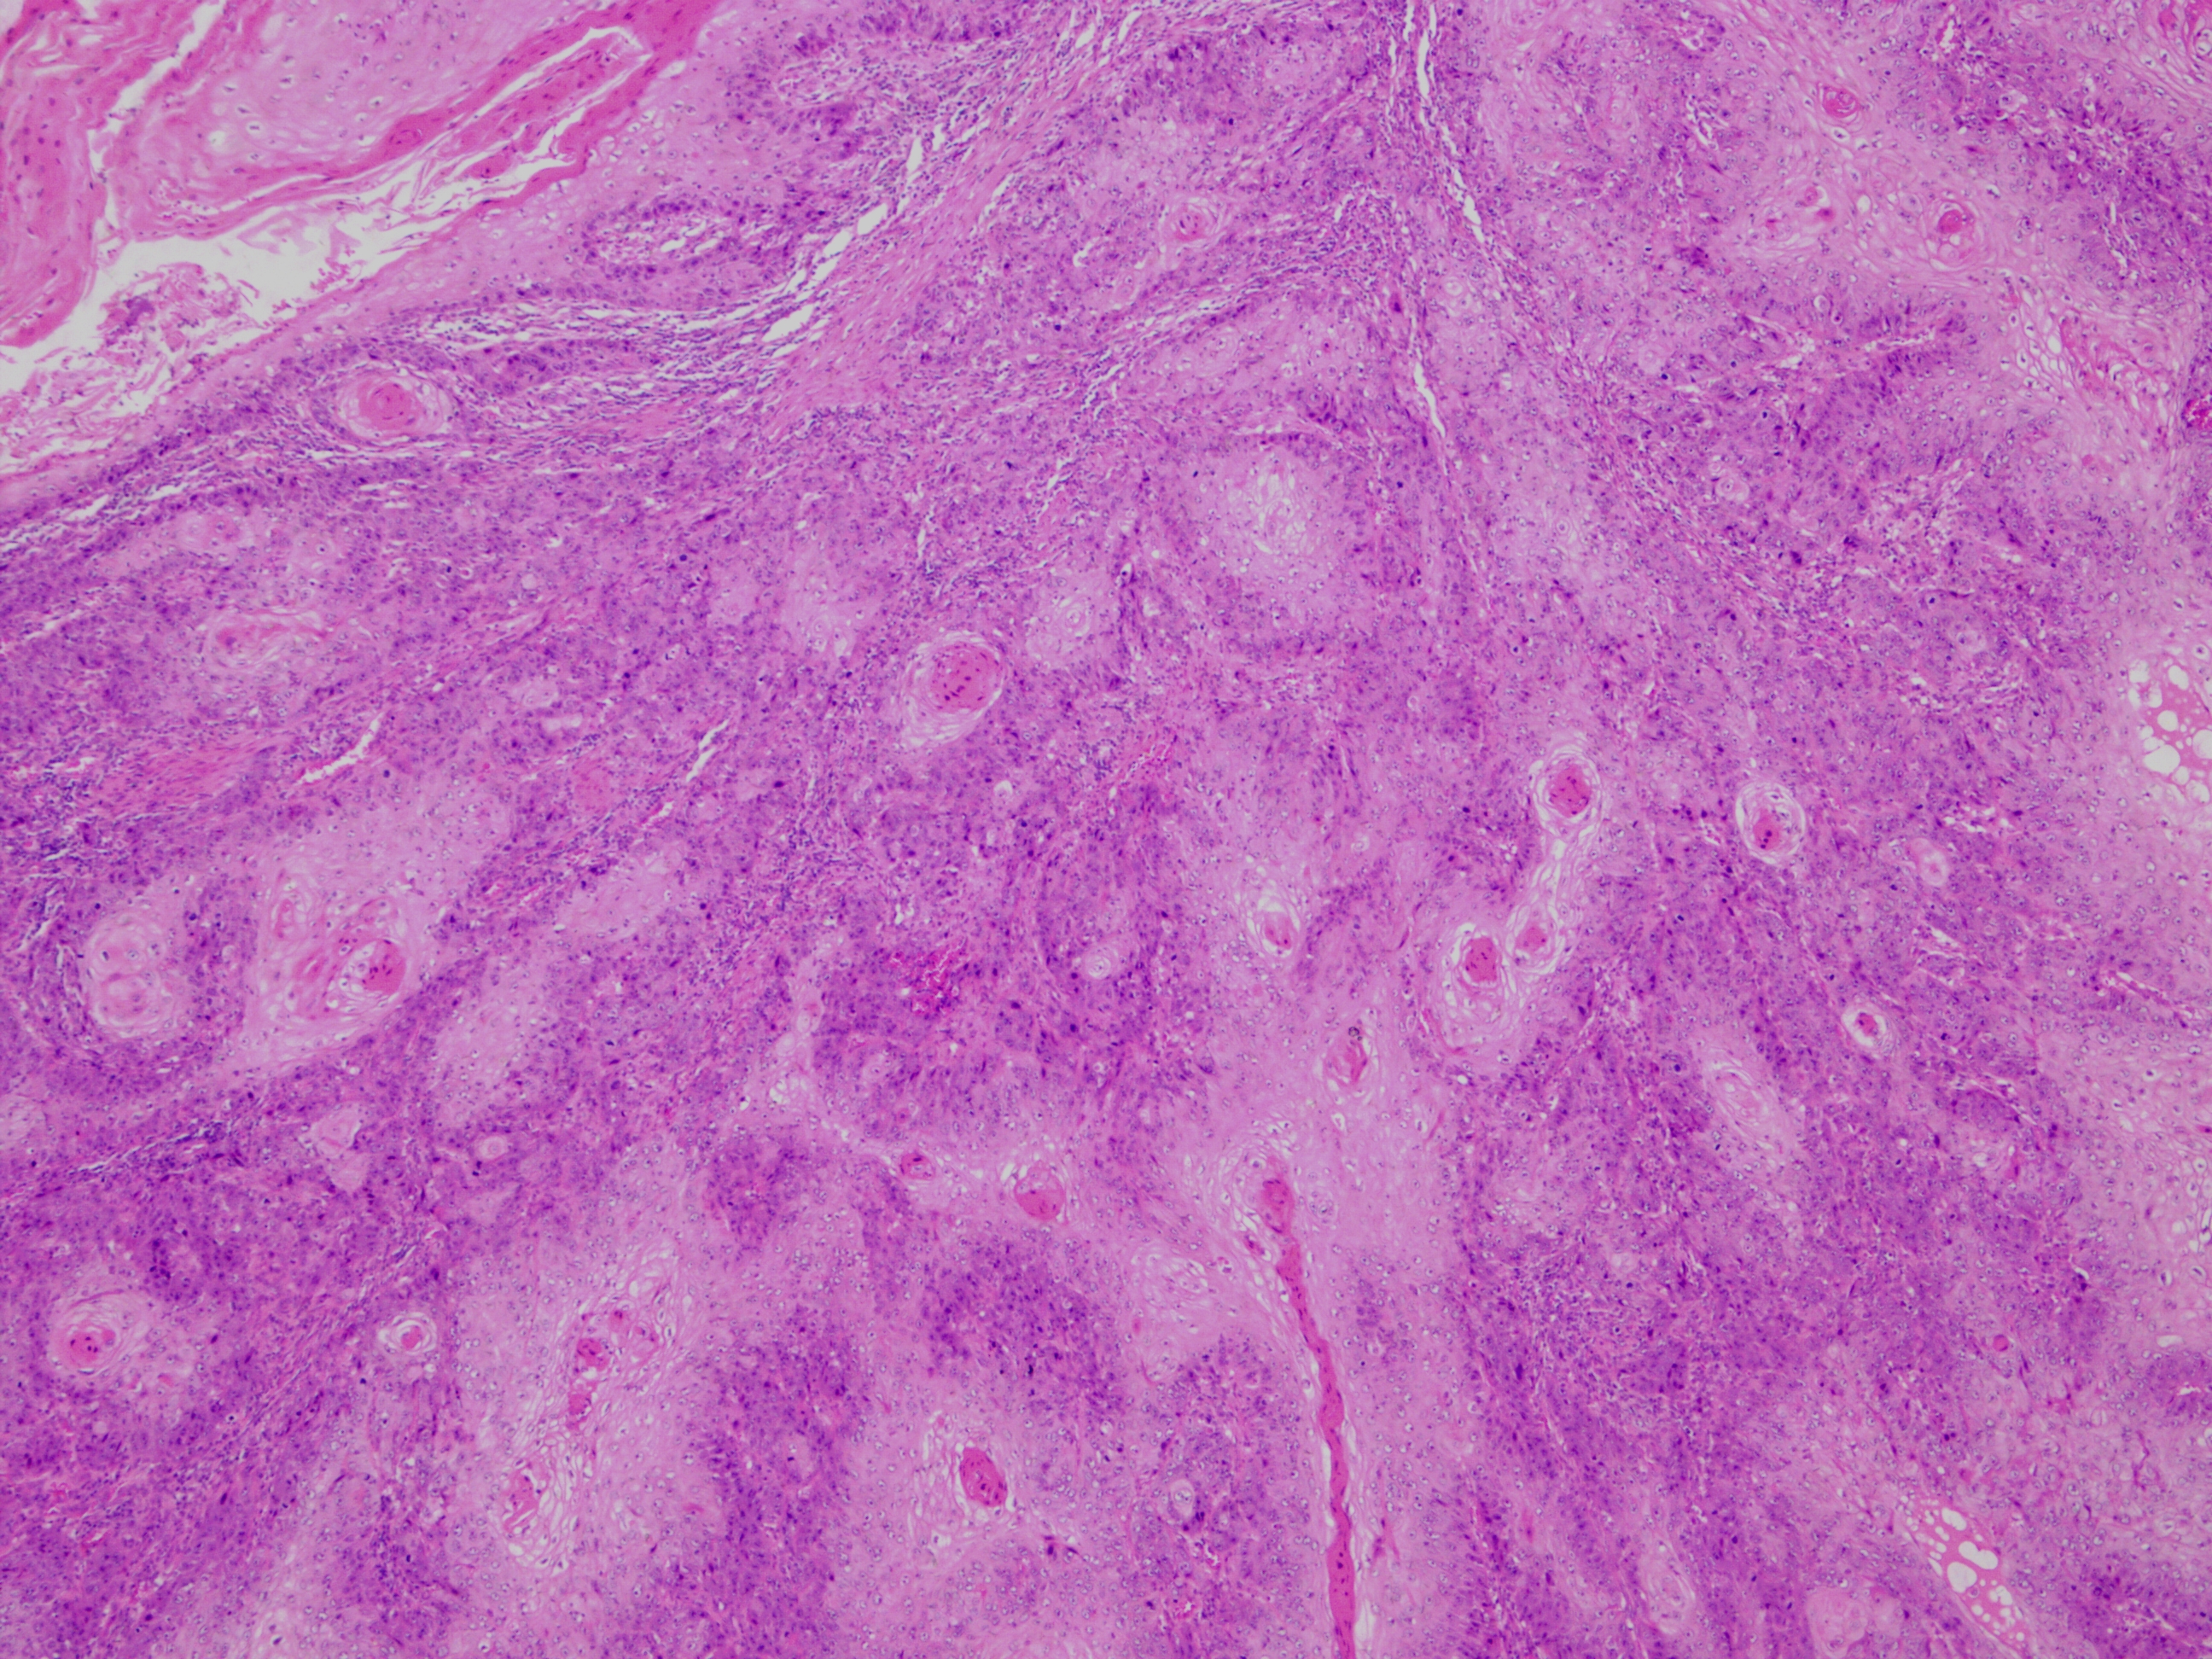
(H&E, original magnification ×40)
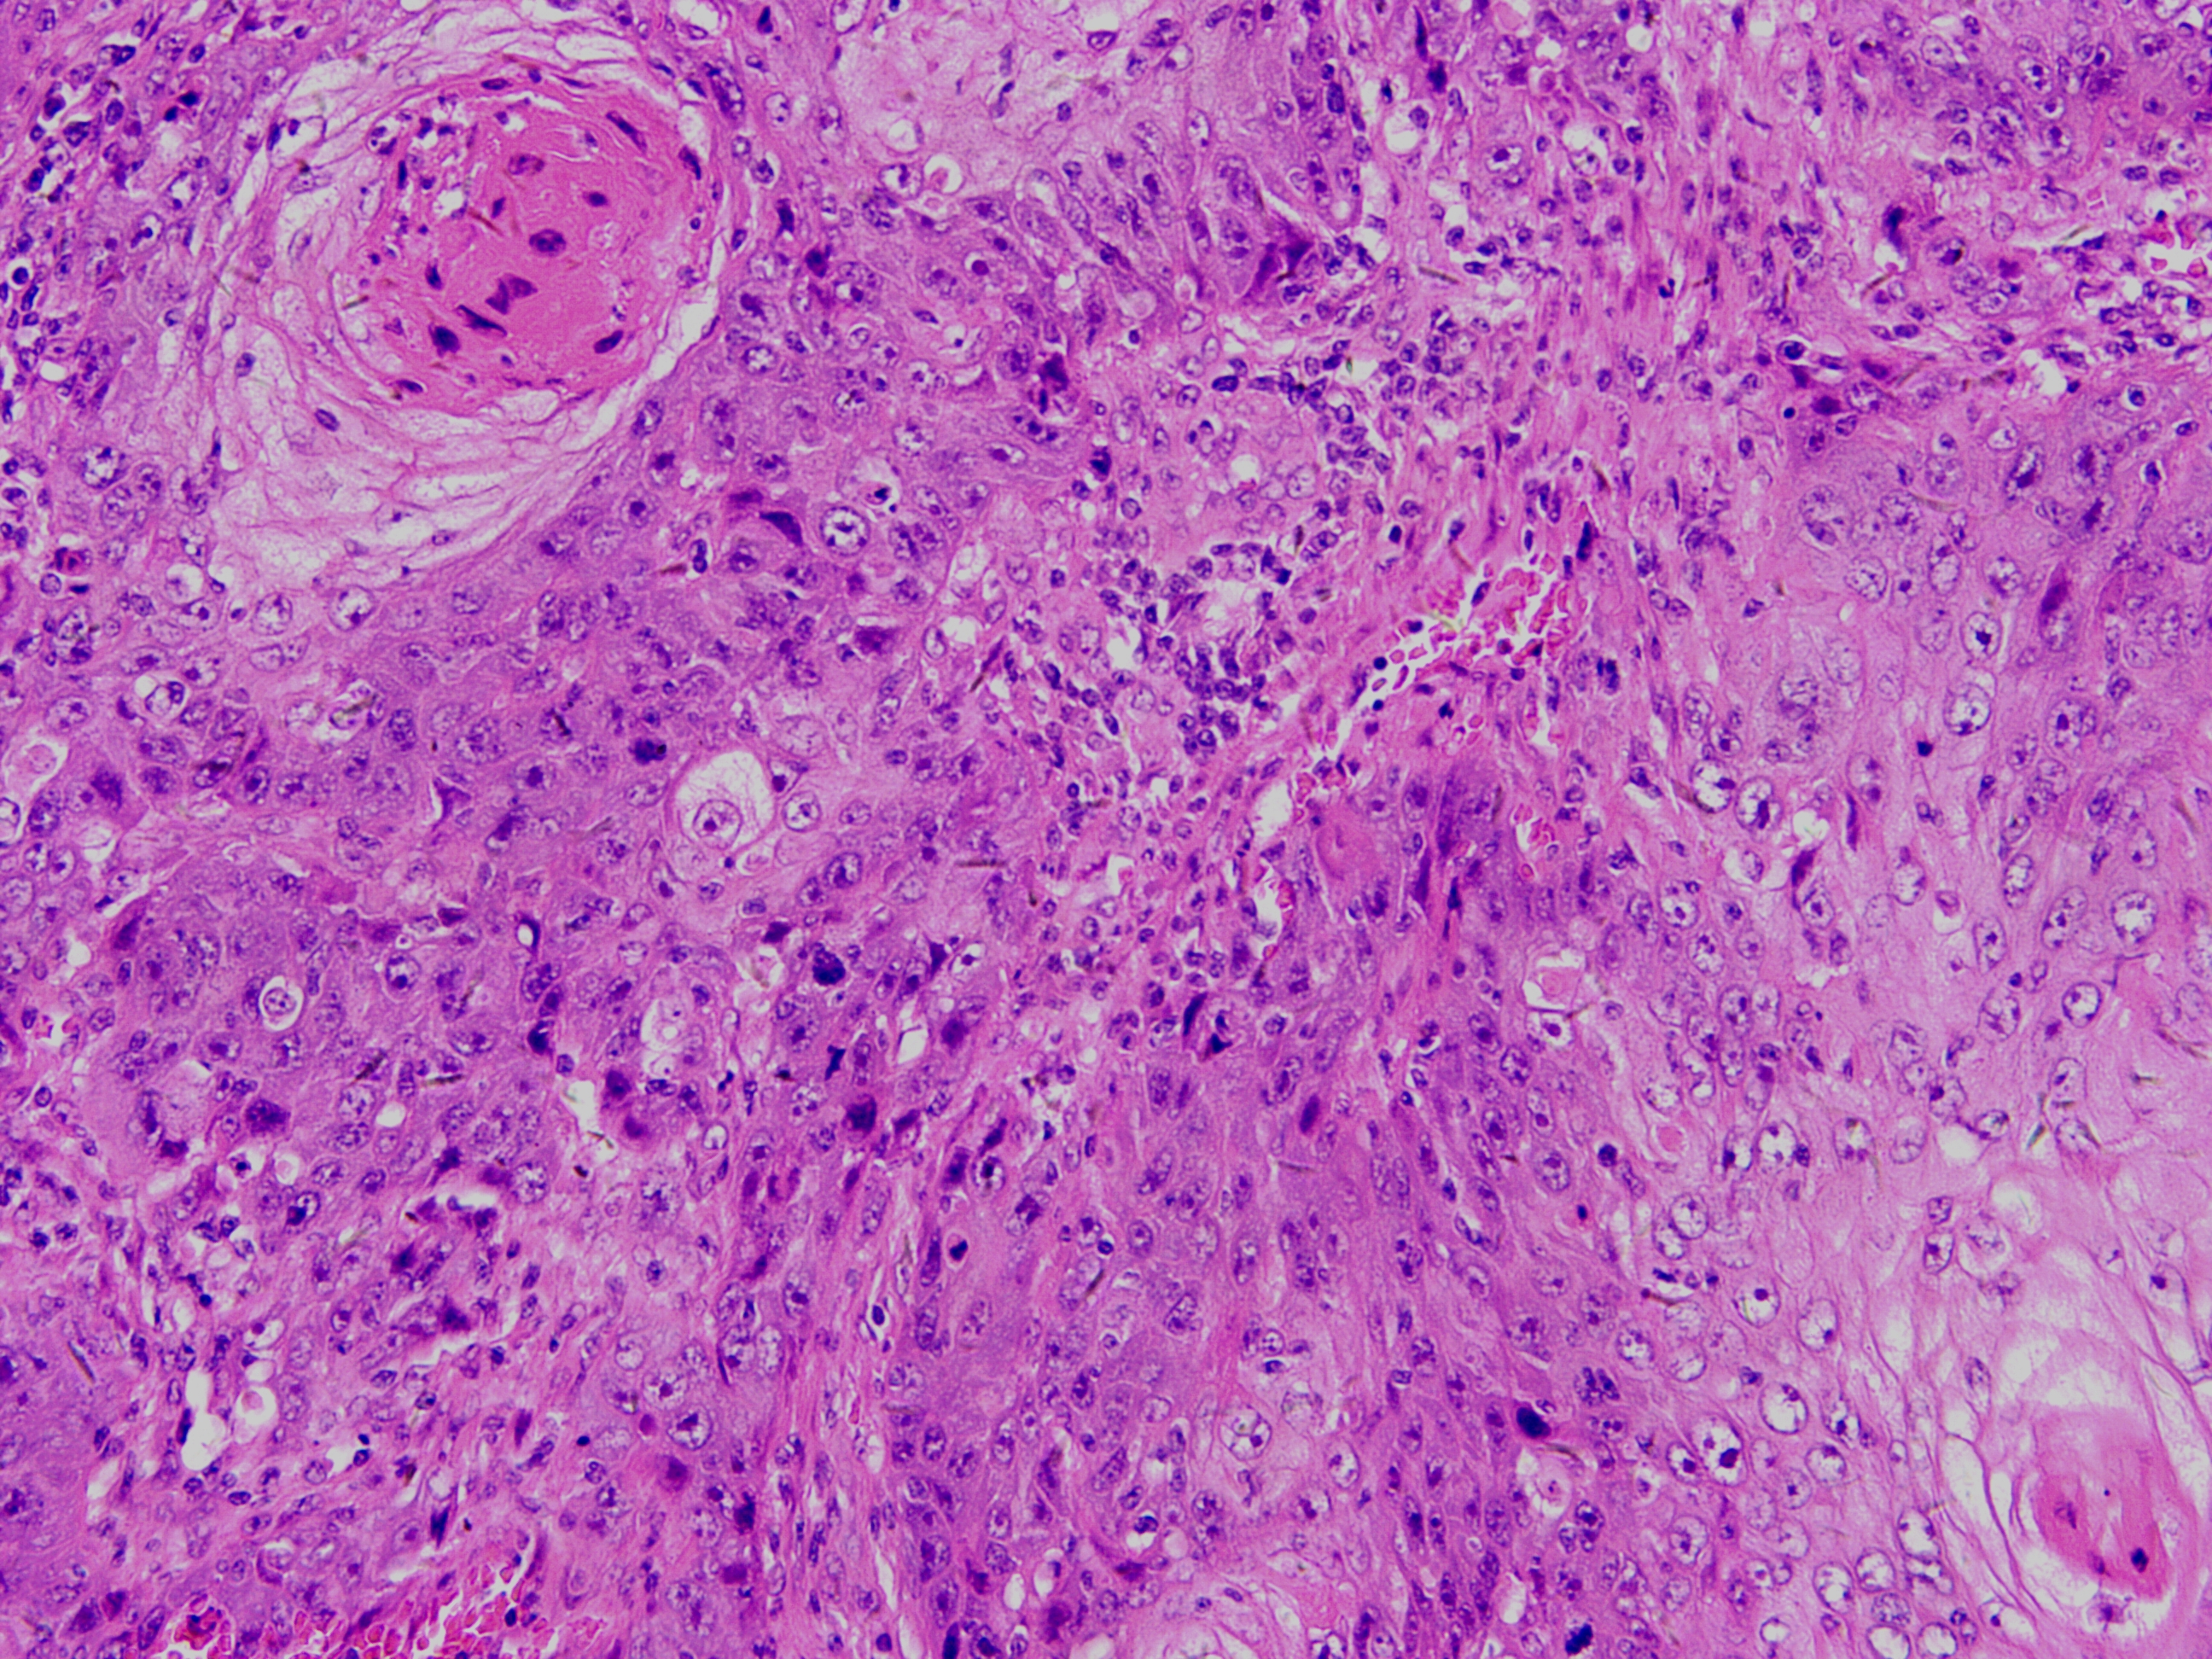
(H&E, original magnification ×200)
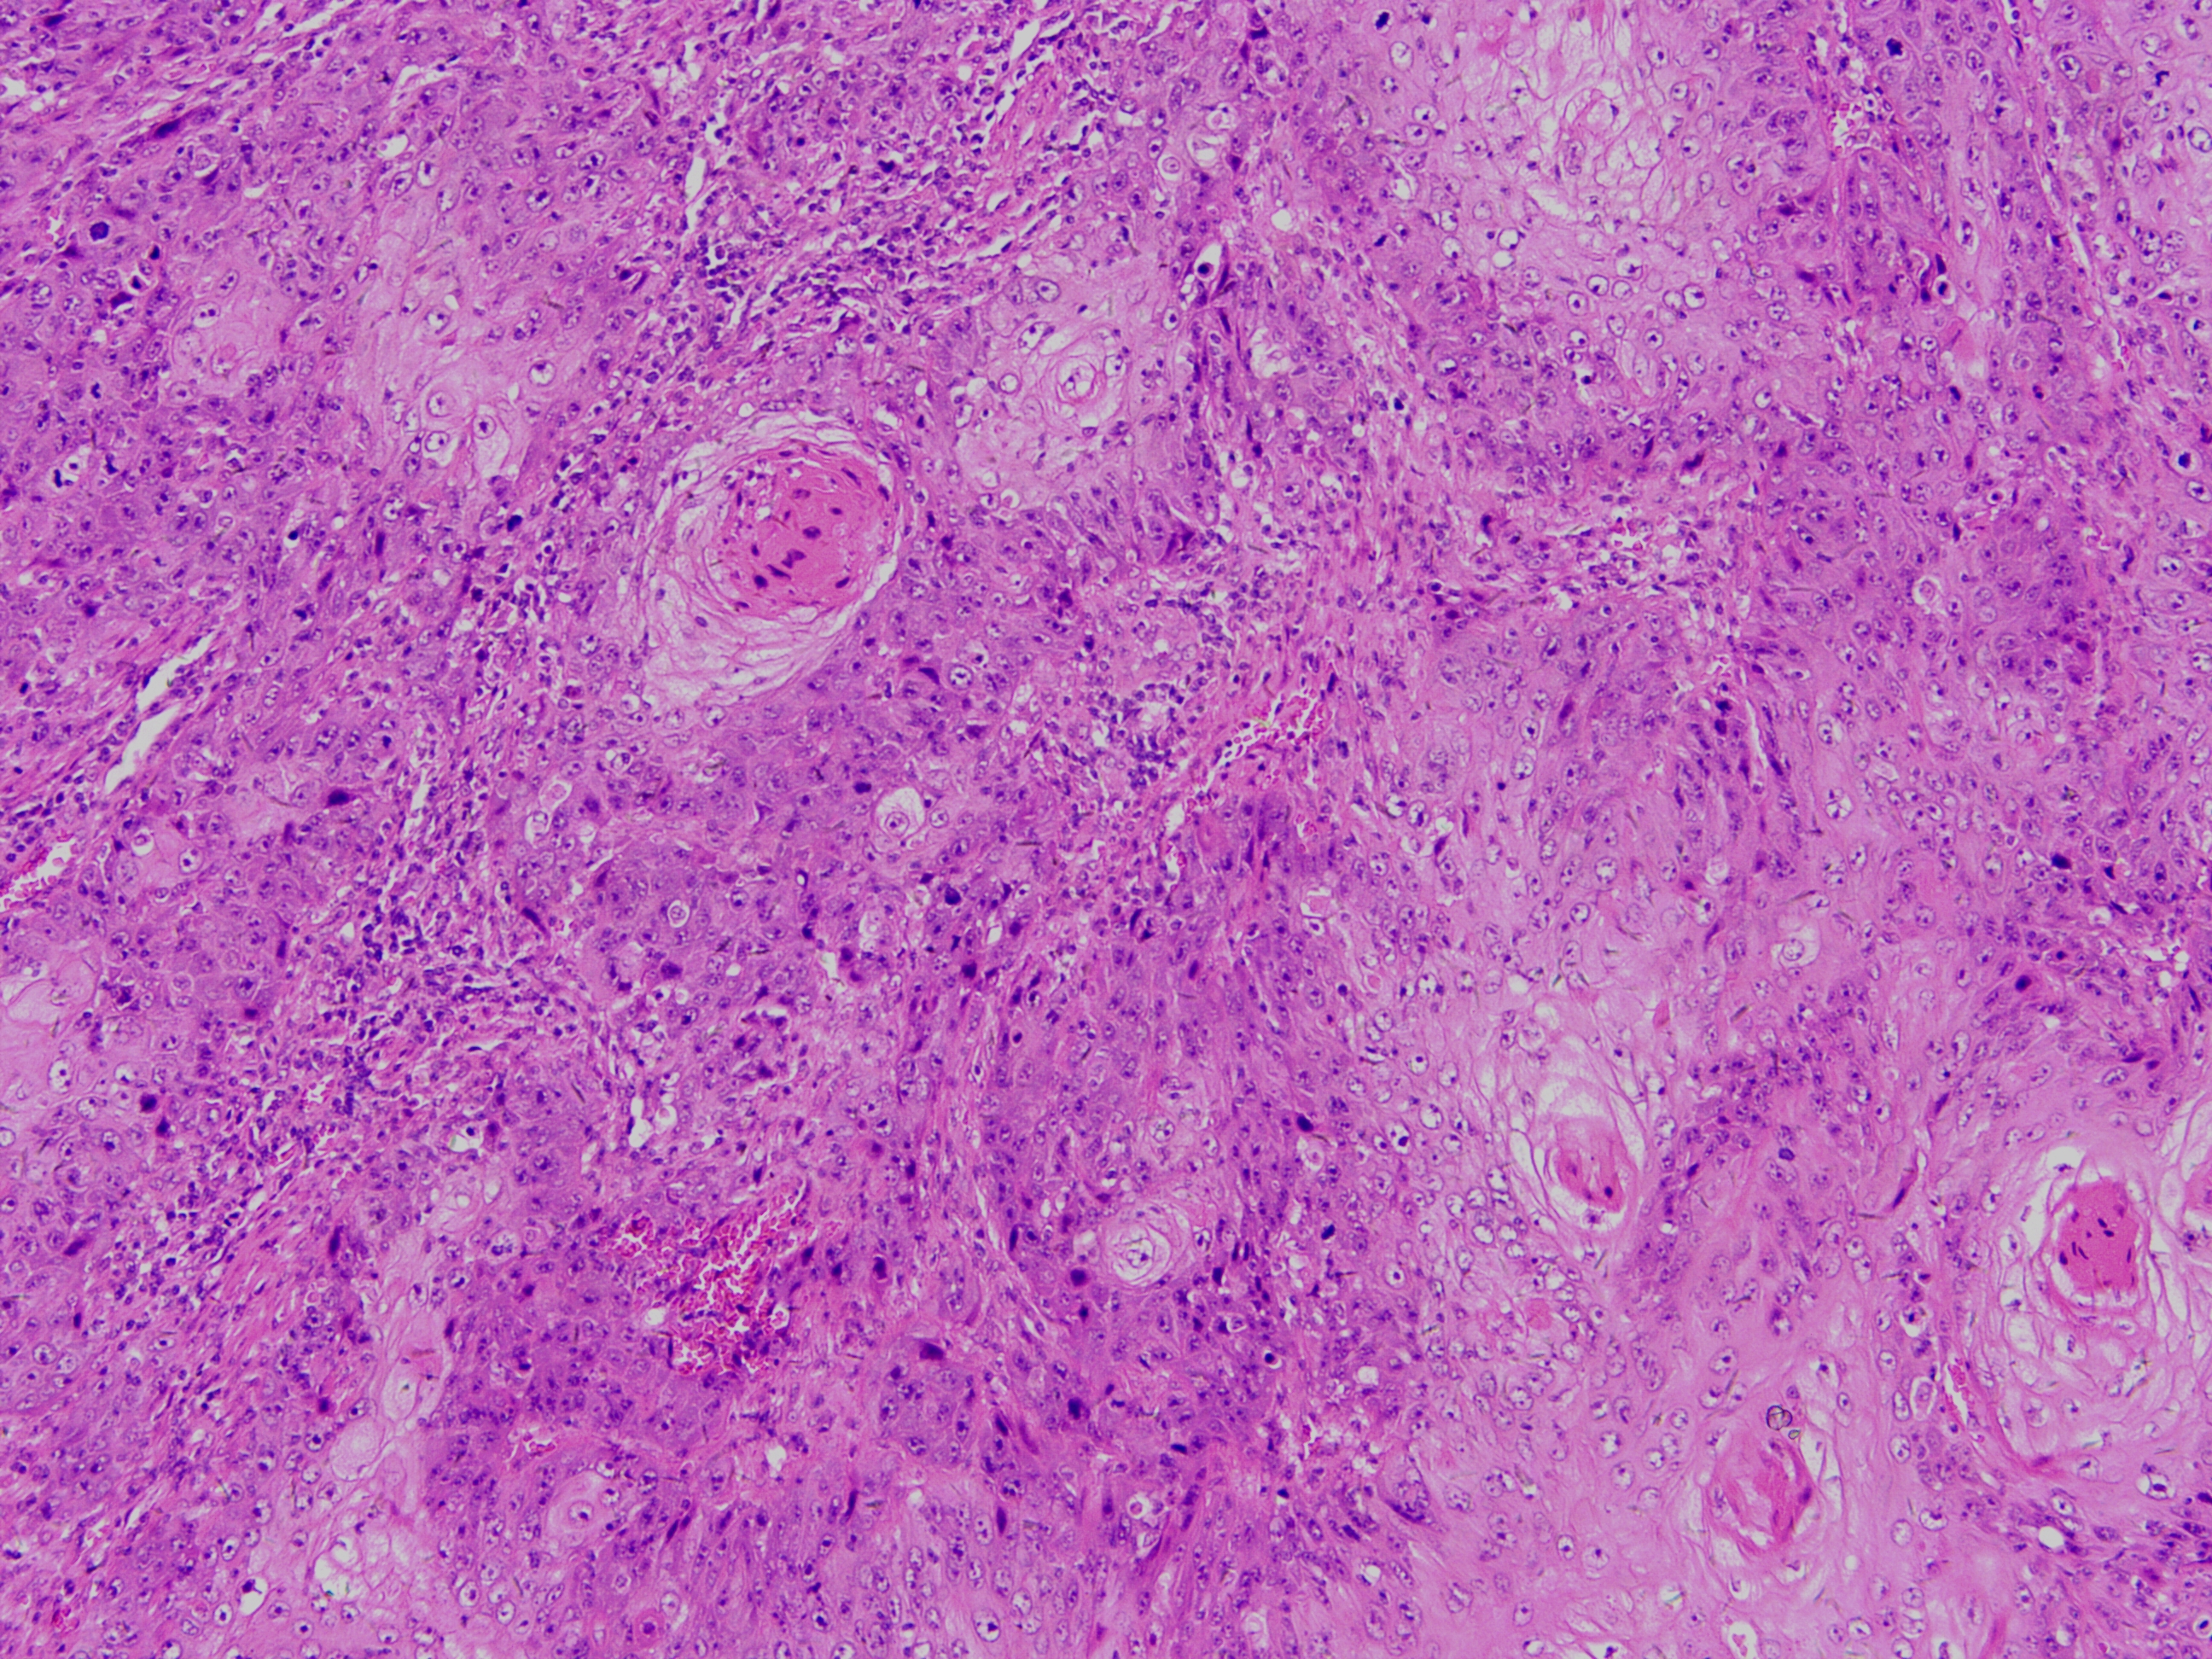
(H&E, original magnification ×100)
H&E section from the gingiva or jaw showing the central part of the tumor.
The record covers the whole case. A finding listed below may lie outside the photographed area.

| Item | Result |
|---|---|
| Diagnosis | oral squamous cell carcinoma |
| Histologic grade | well differentiated |
| Vascular invasion | not recorded |
| Perineural invasion | not recorded |
| Metastasis to head and neck lymph nodes | not recorded |
| Surgical margin | clear of tumor |